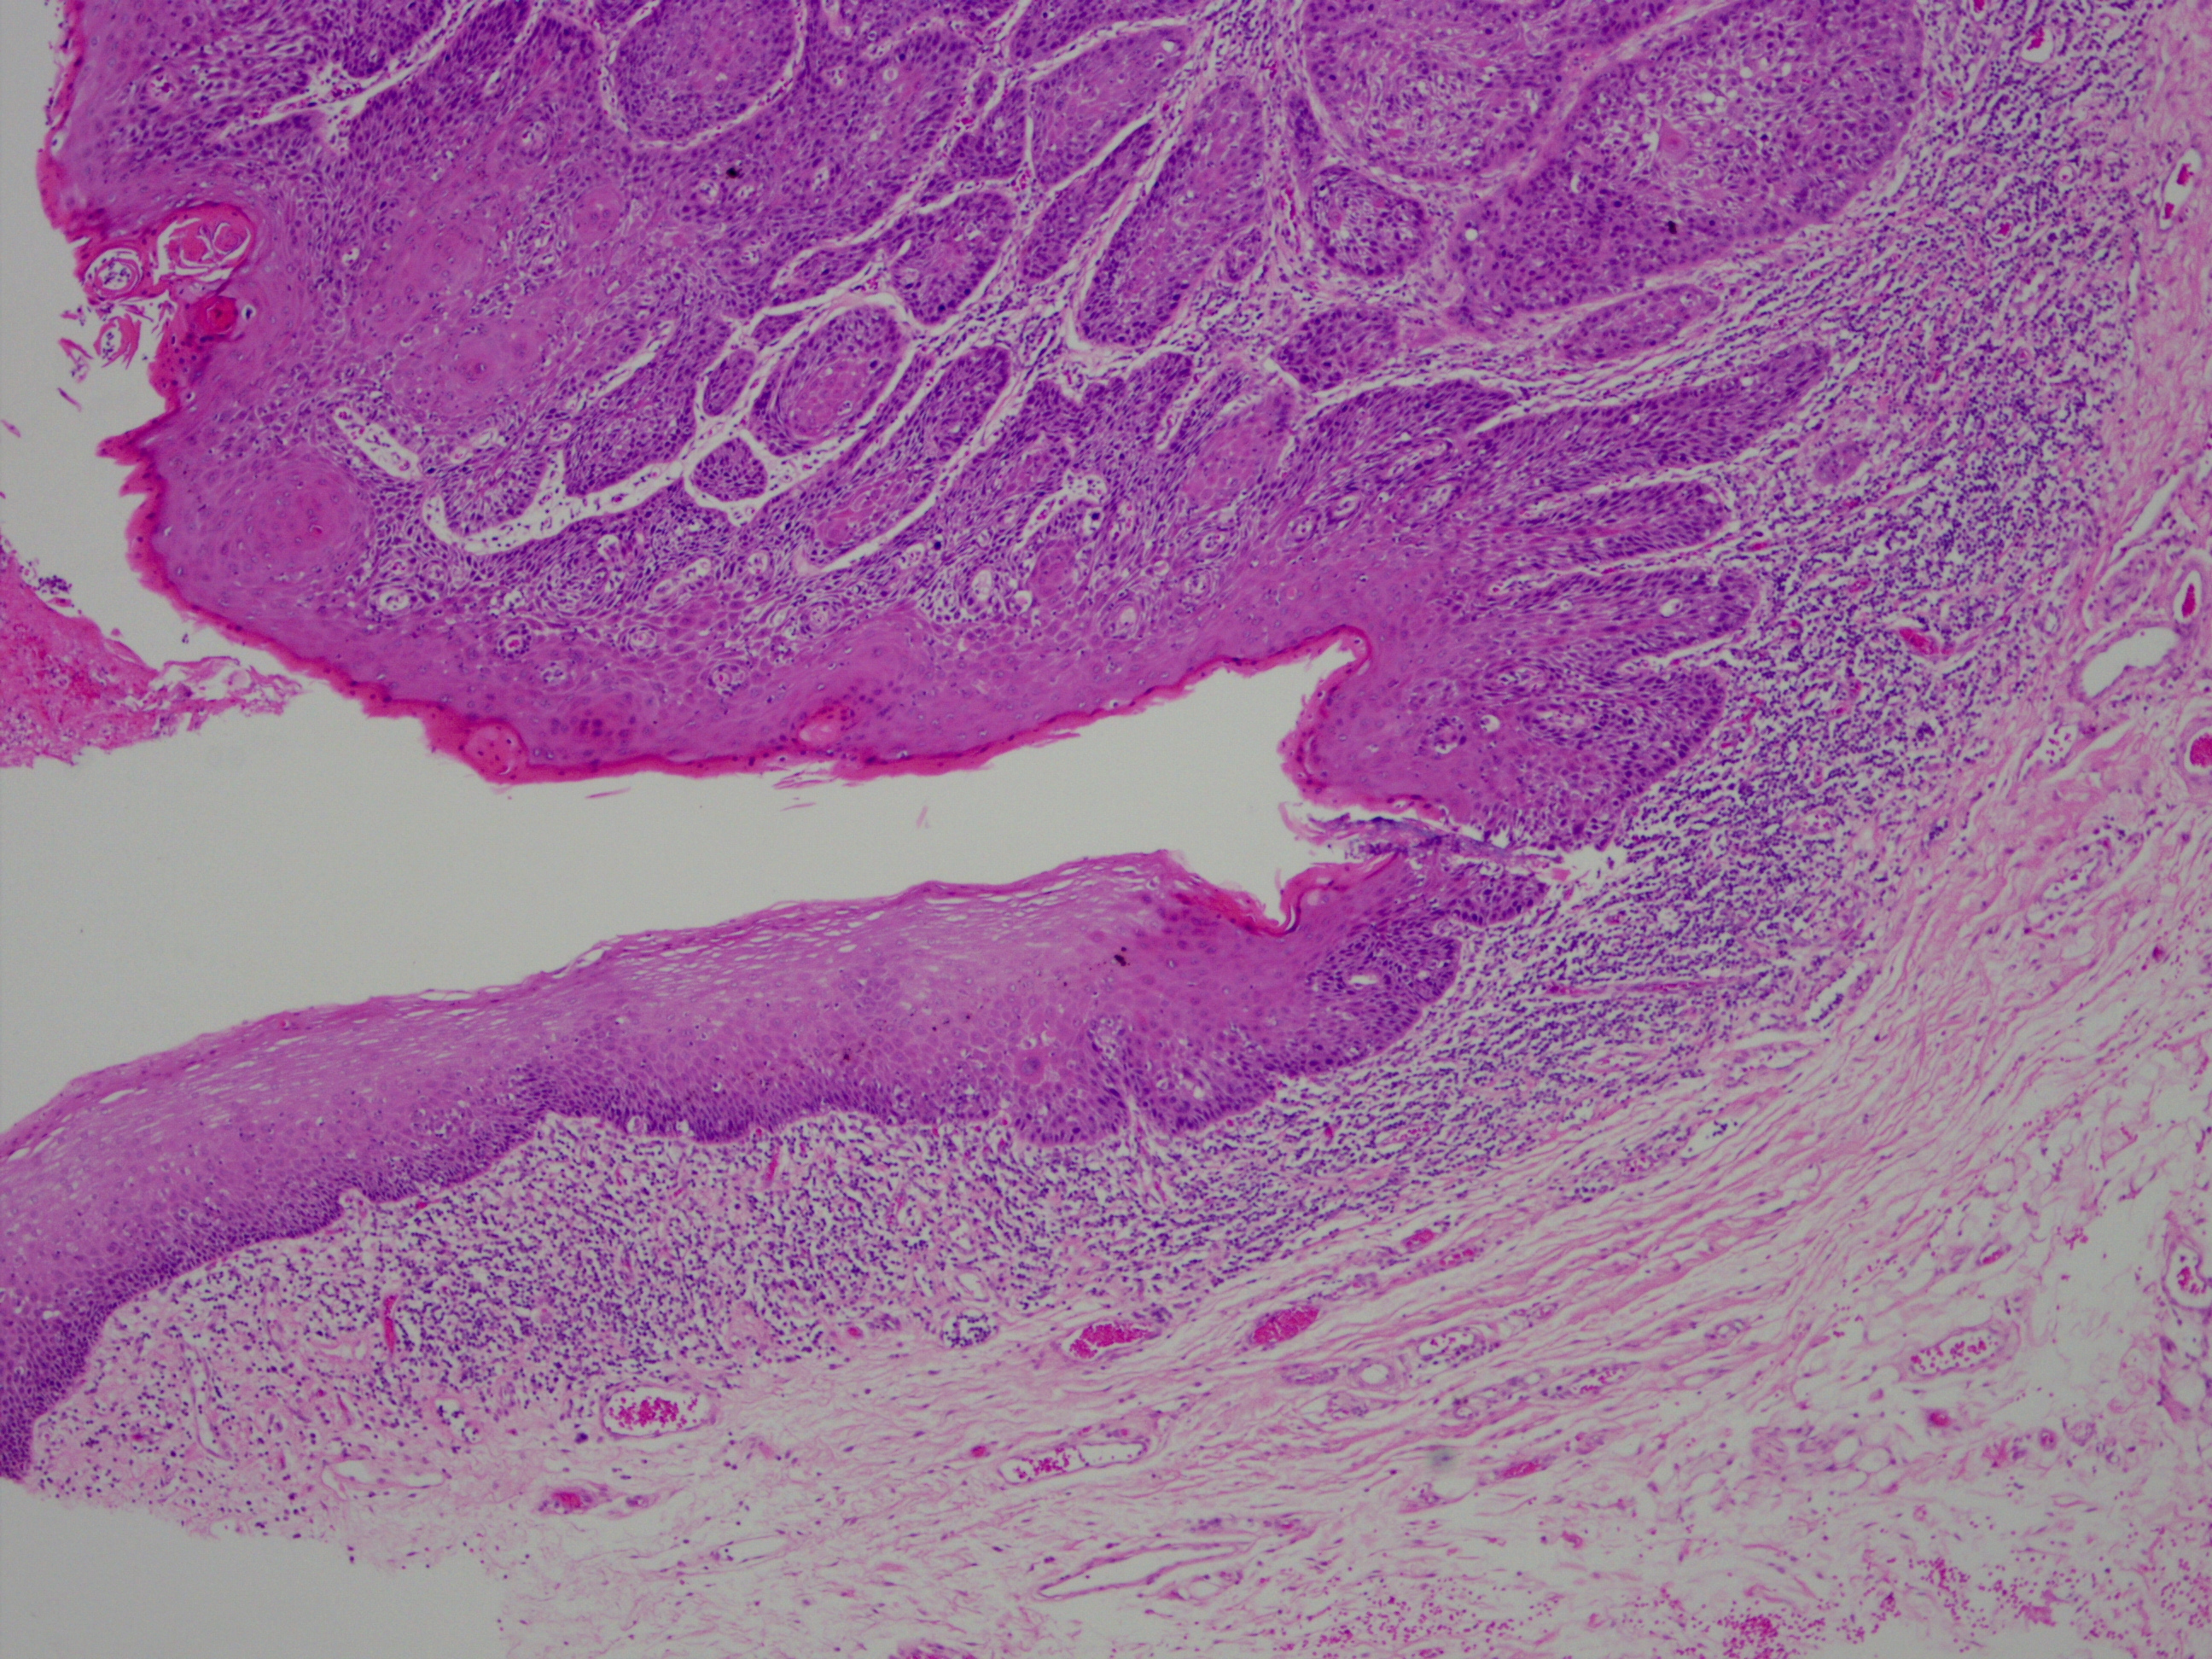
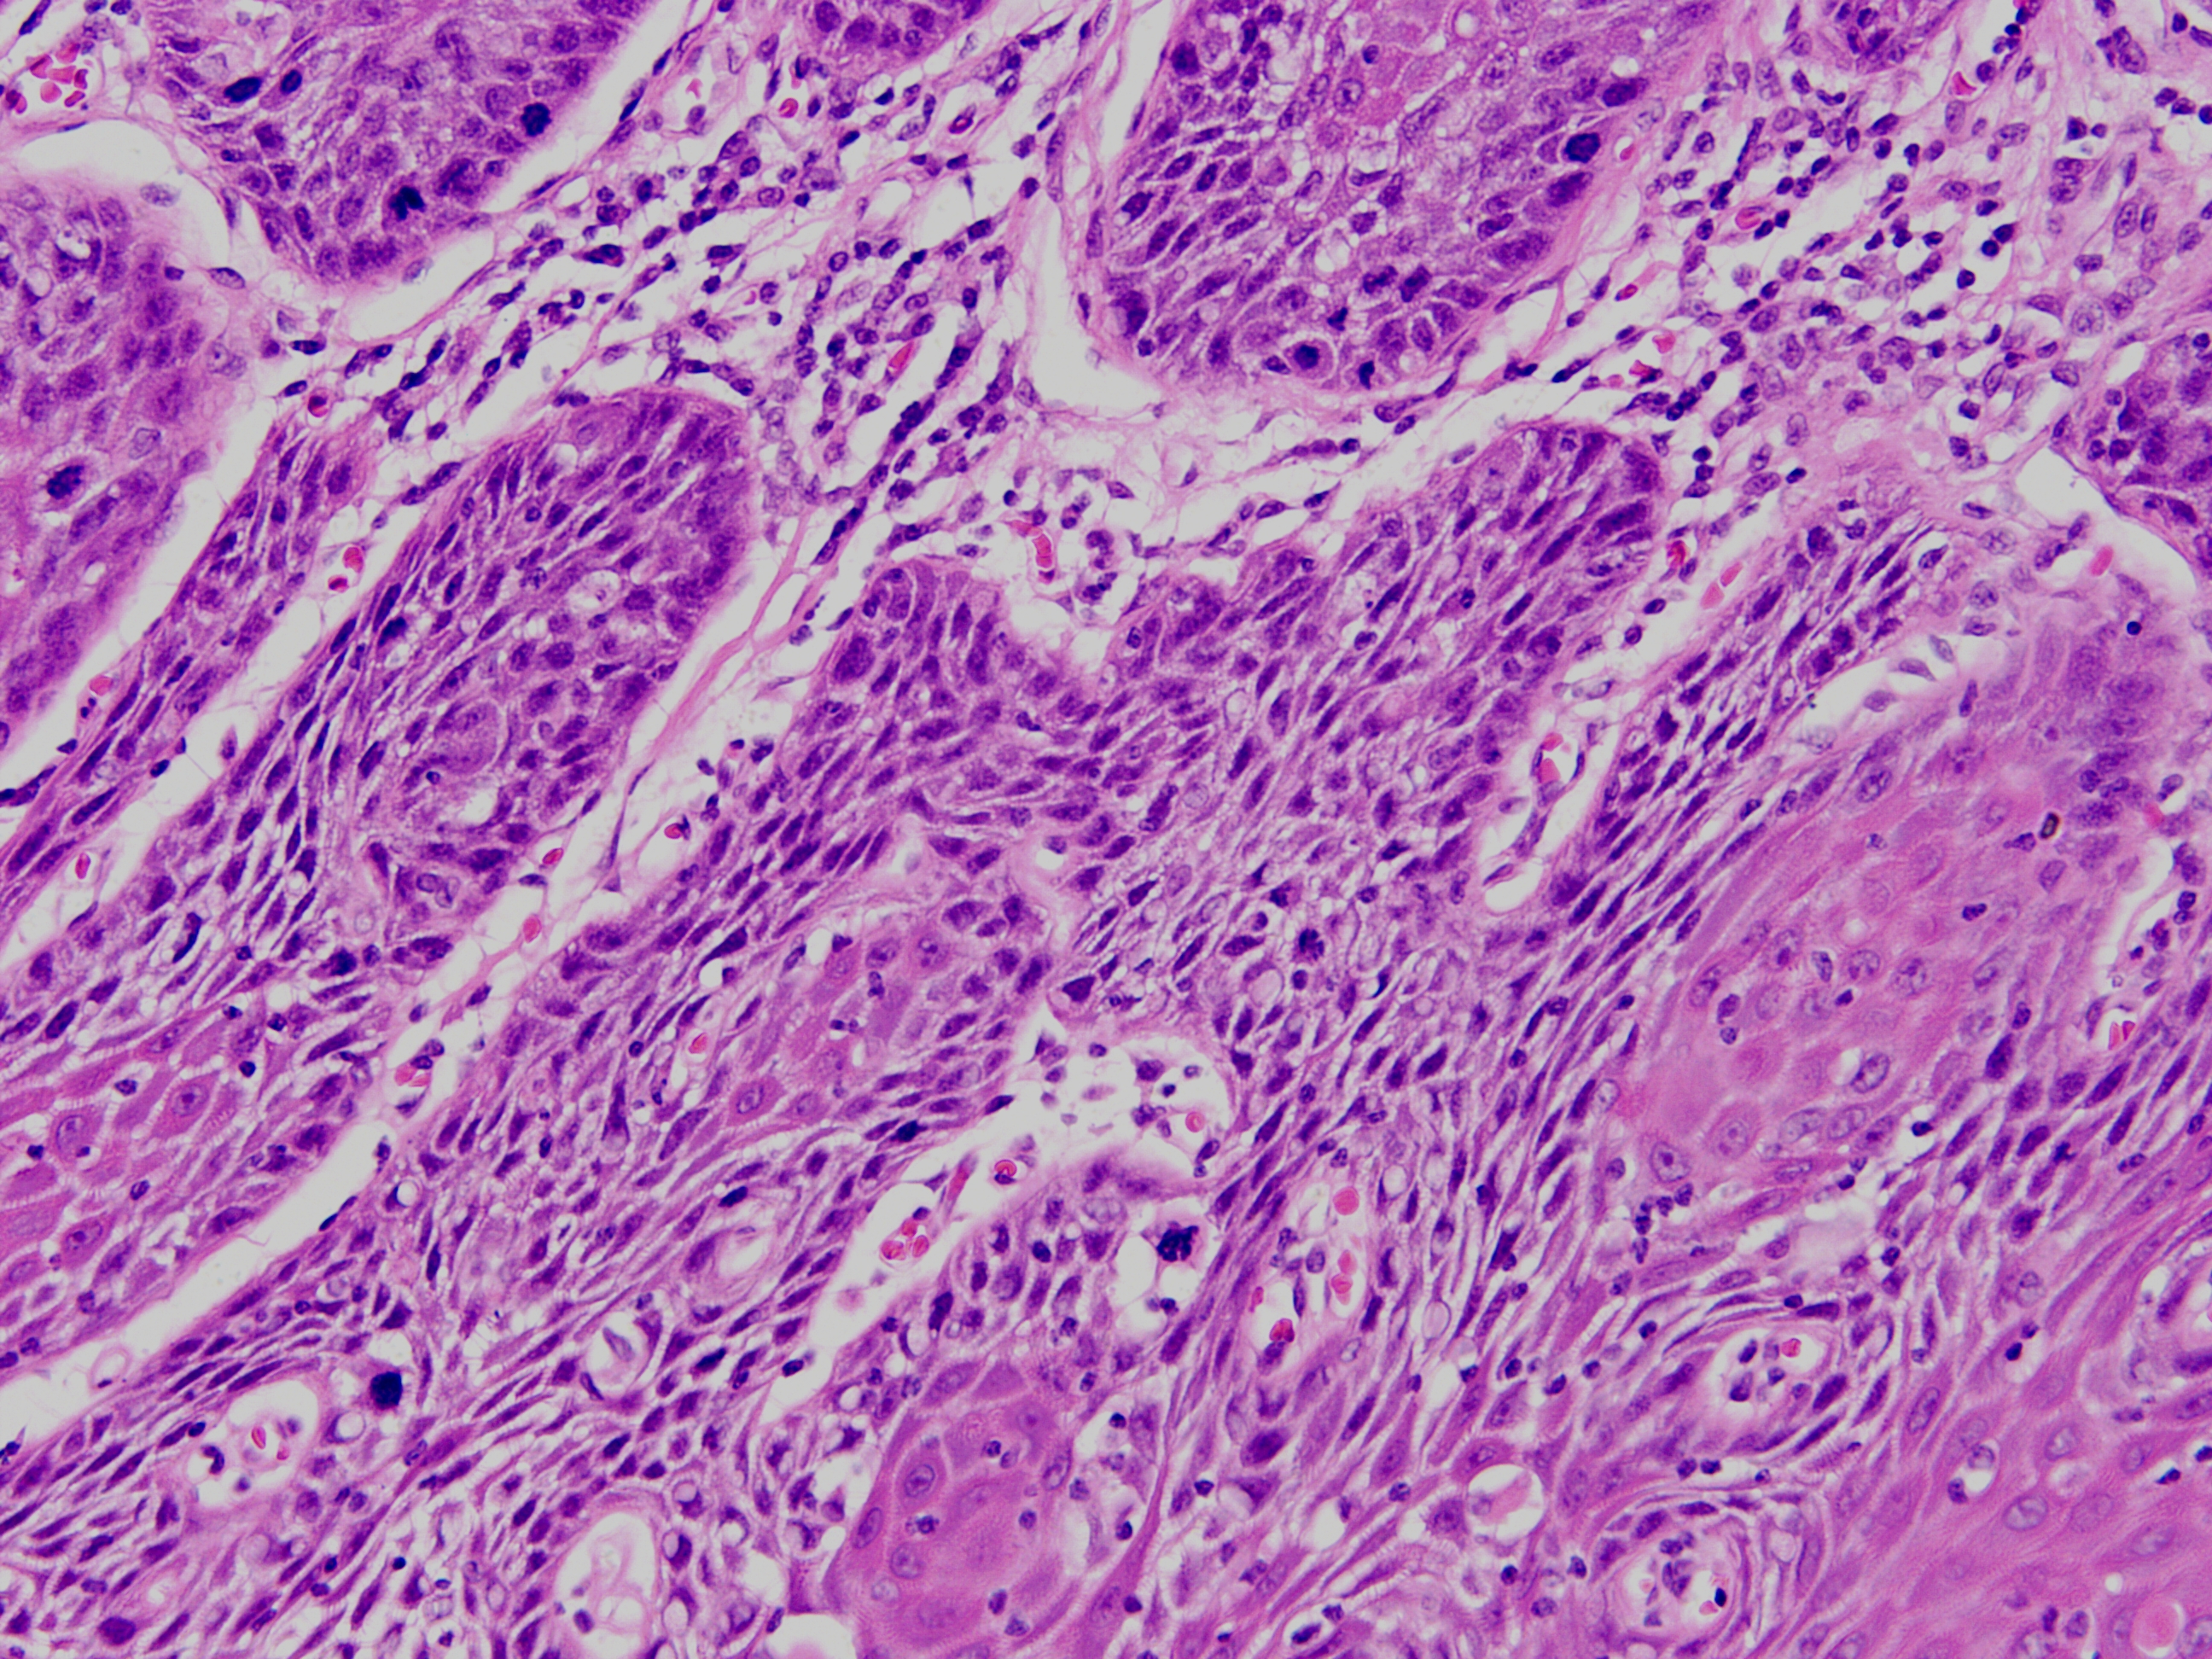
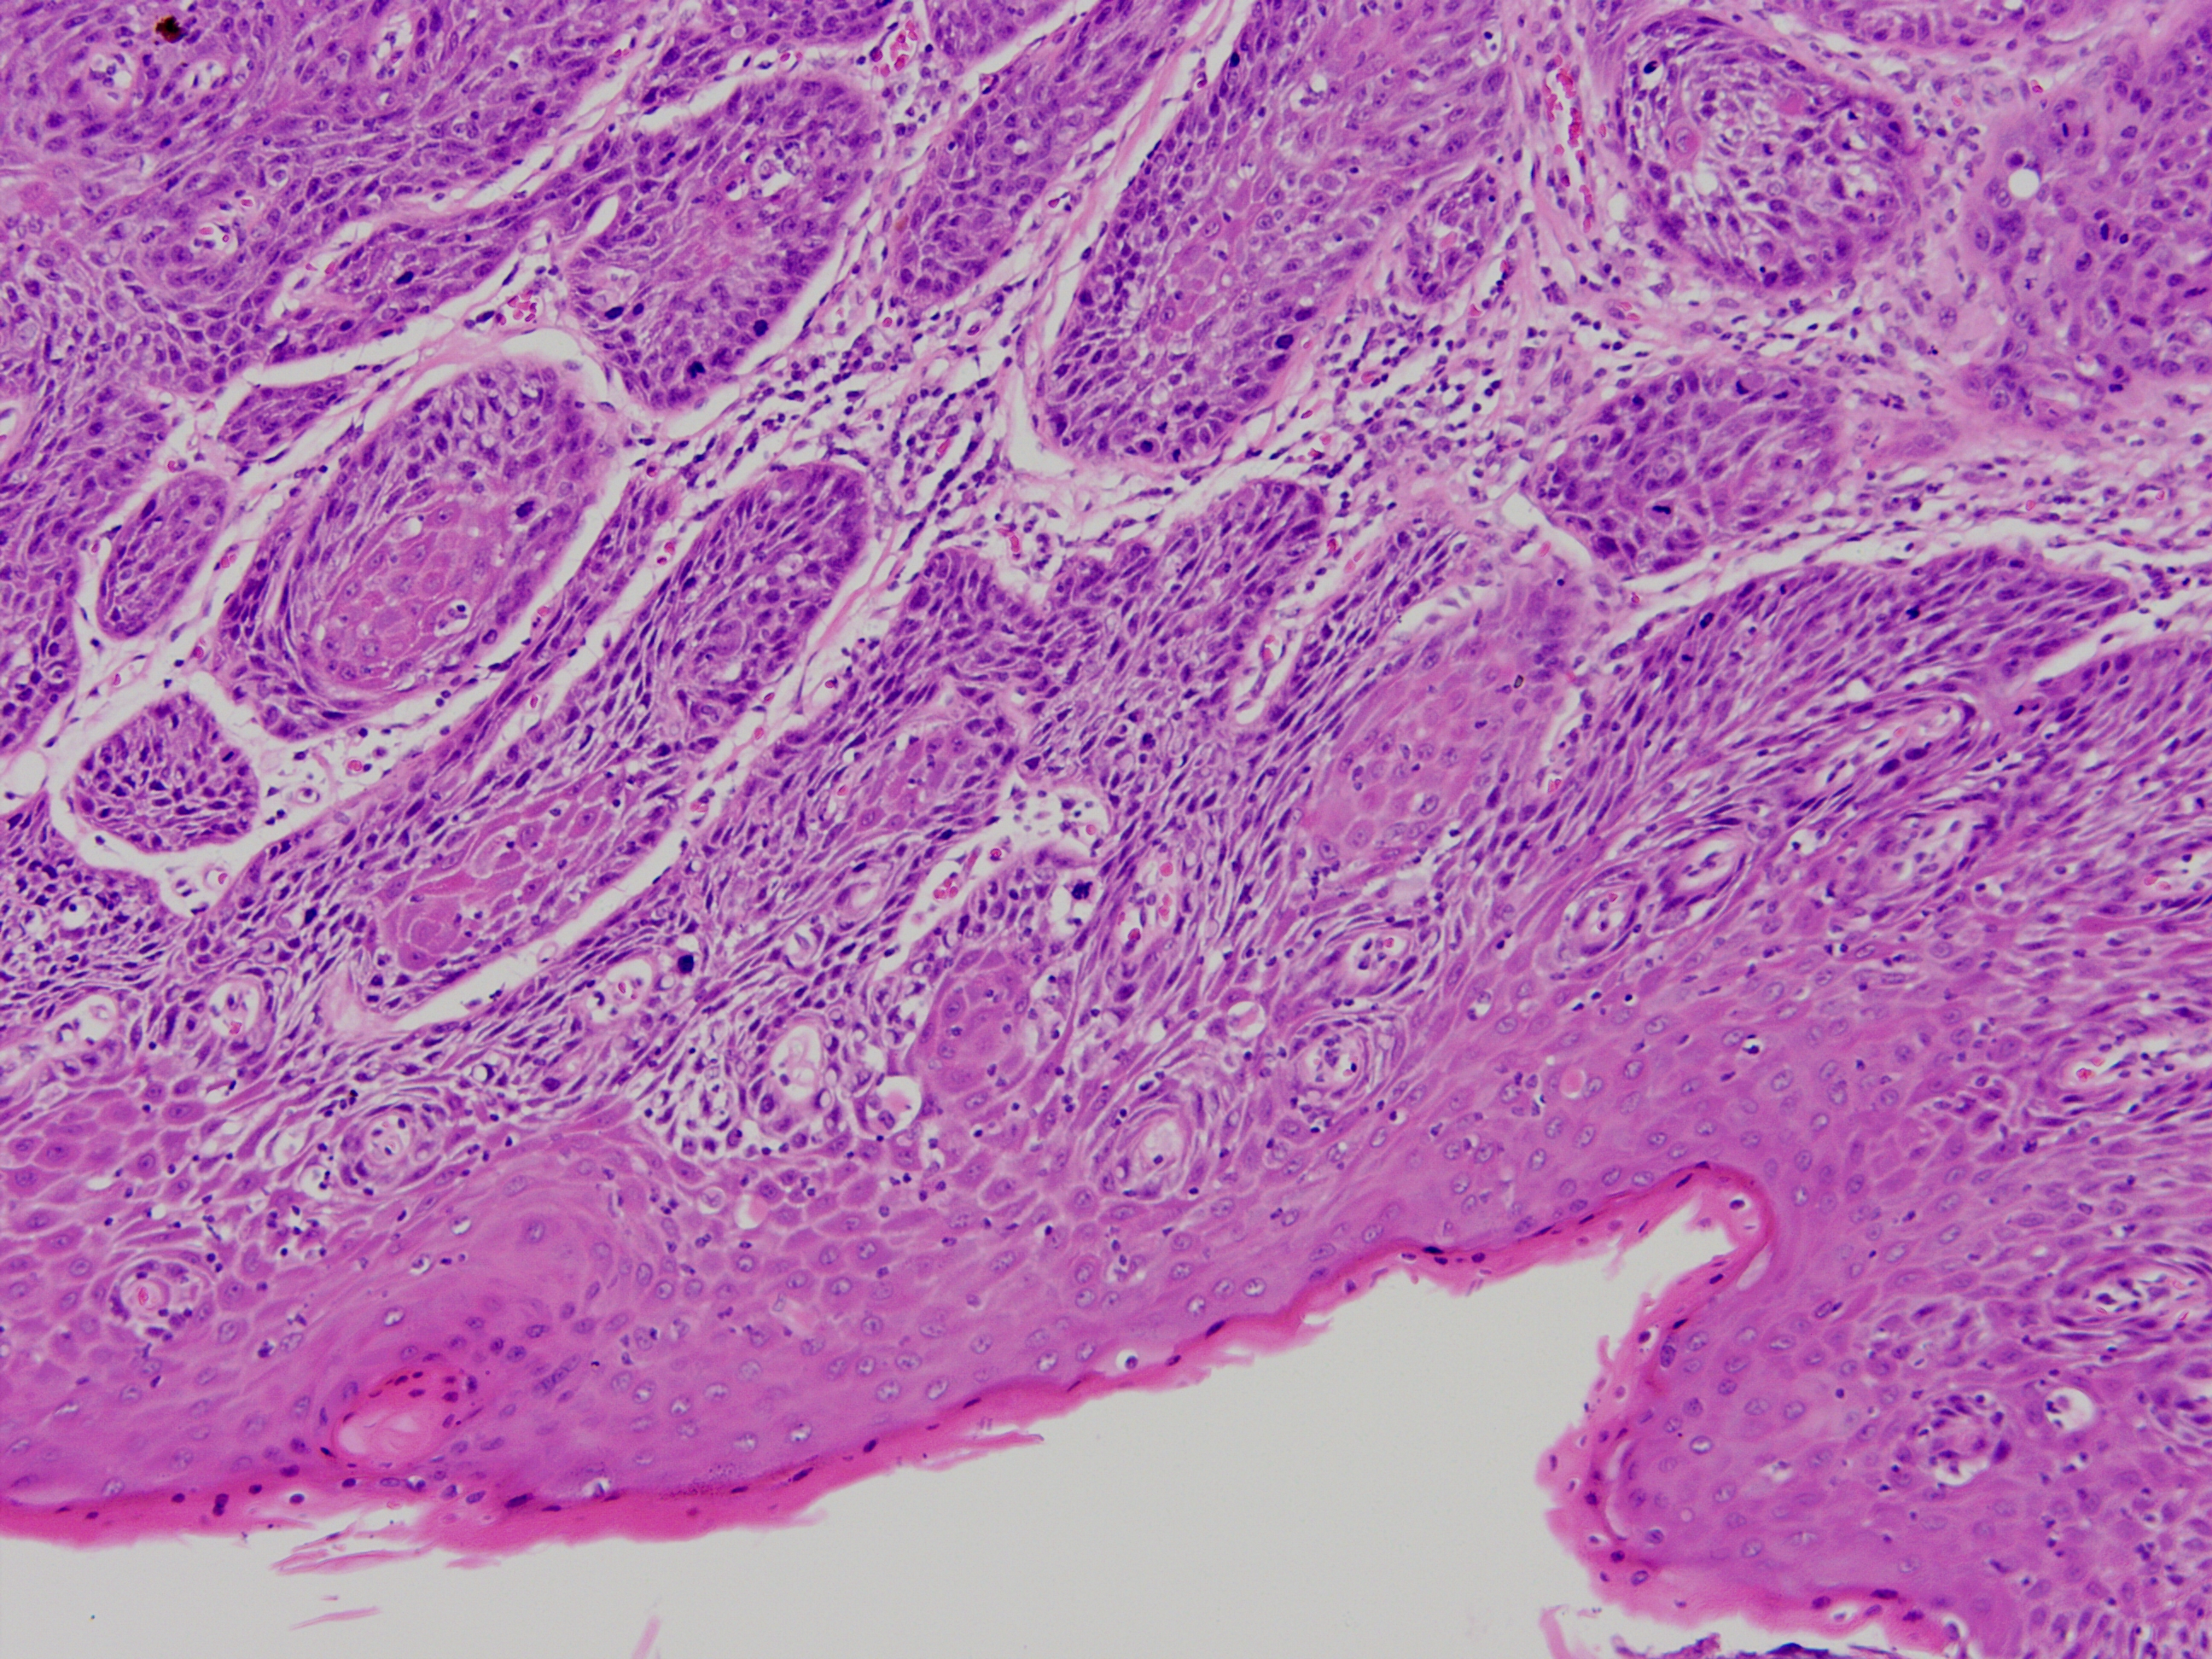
Hematoxylin and eosin section from the tongue, with the tumor photographed through the microscope using 4x, 20x and 10x objectives, in that order.
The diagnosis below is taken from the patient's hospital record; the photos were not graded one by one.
Pathology gave a diagnosis of oral squamous cell carcinoma, moderately differentiated.